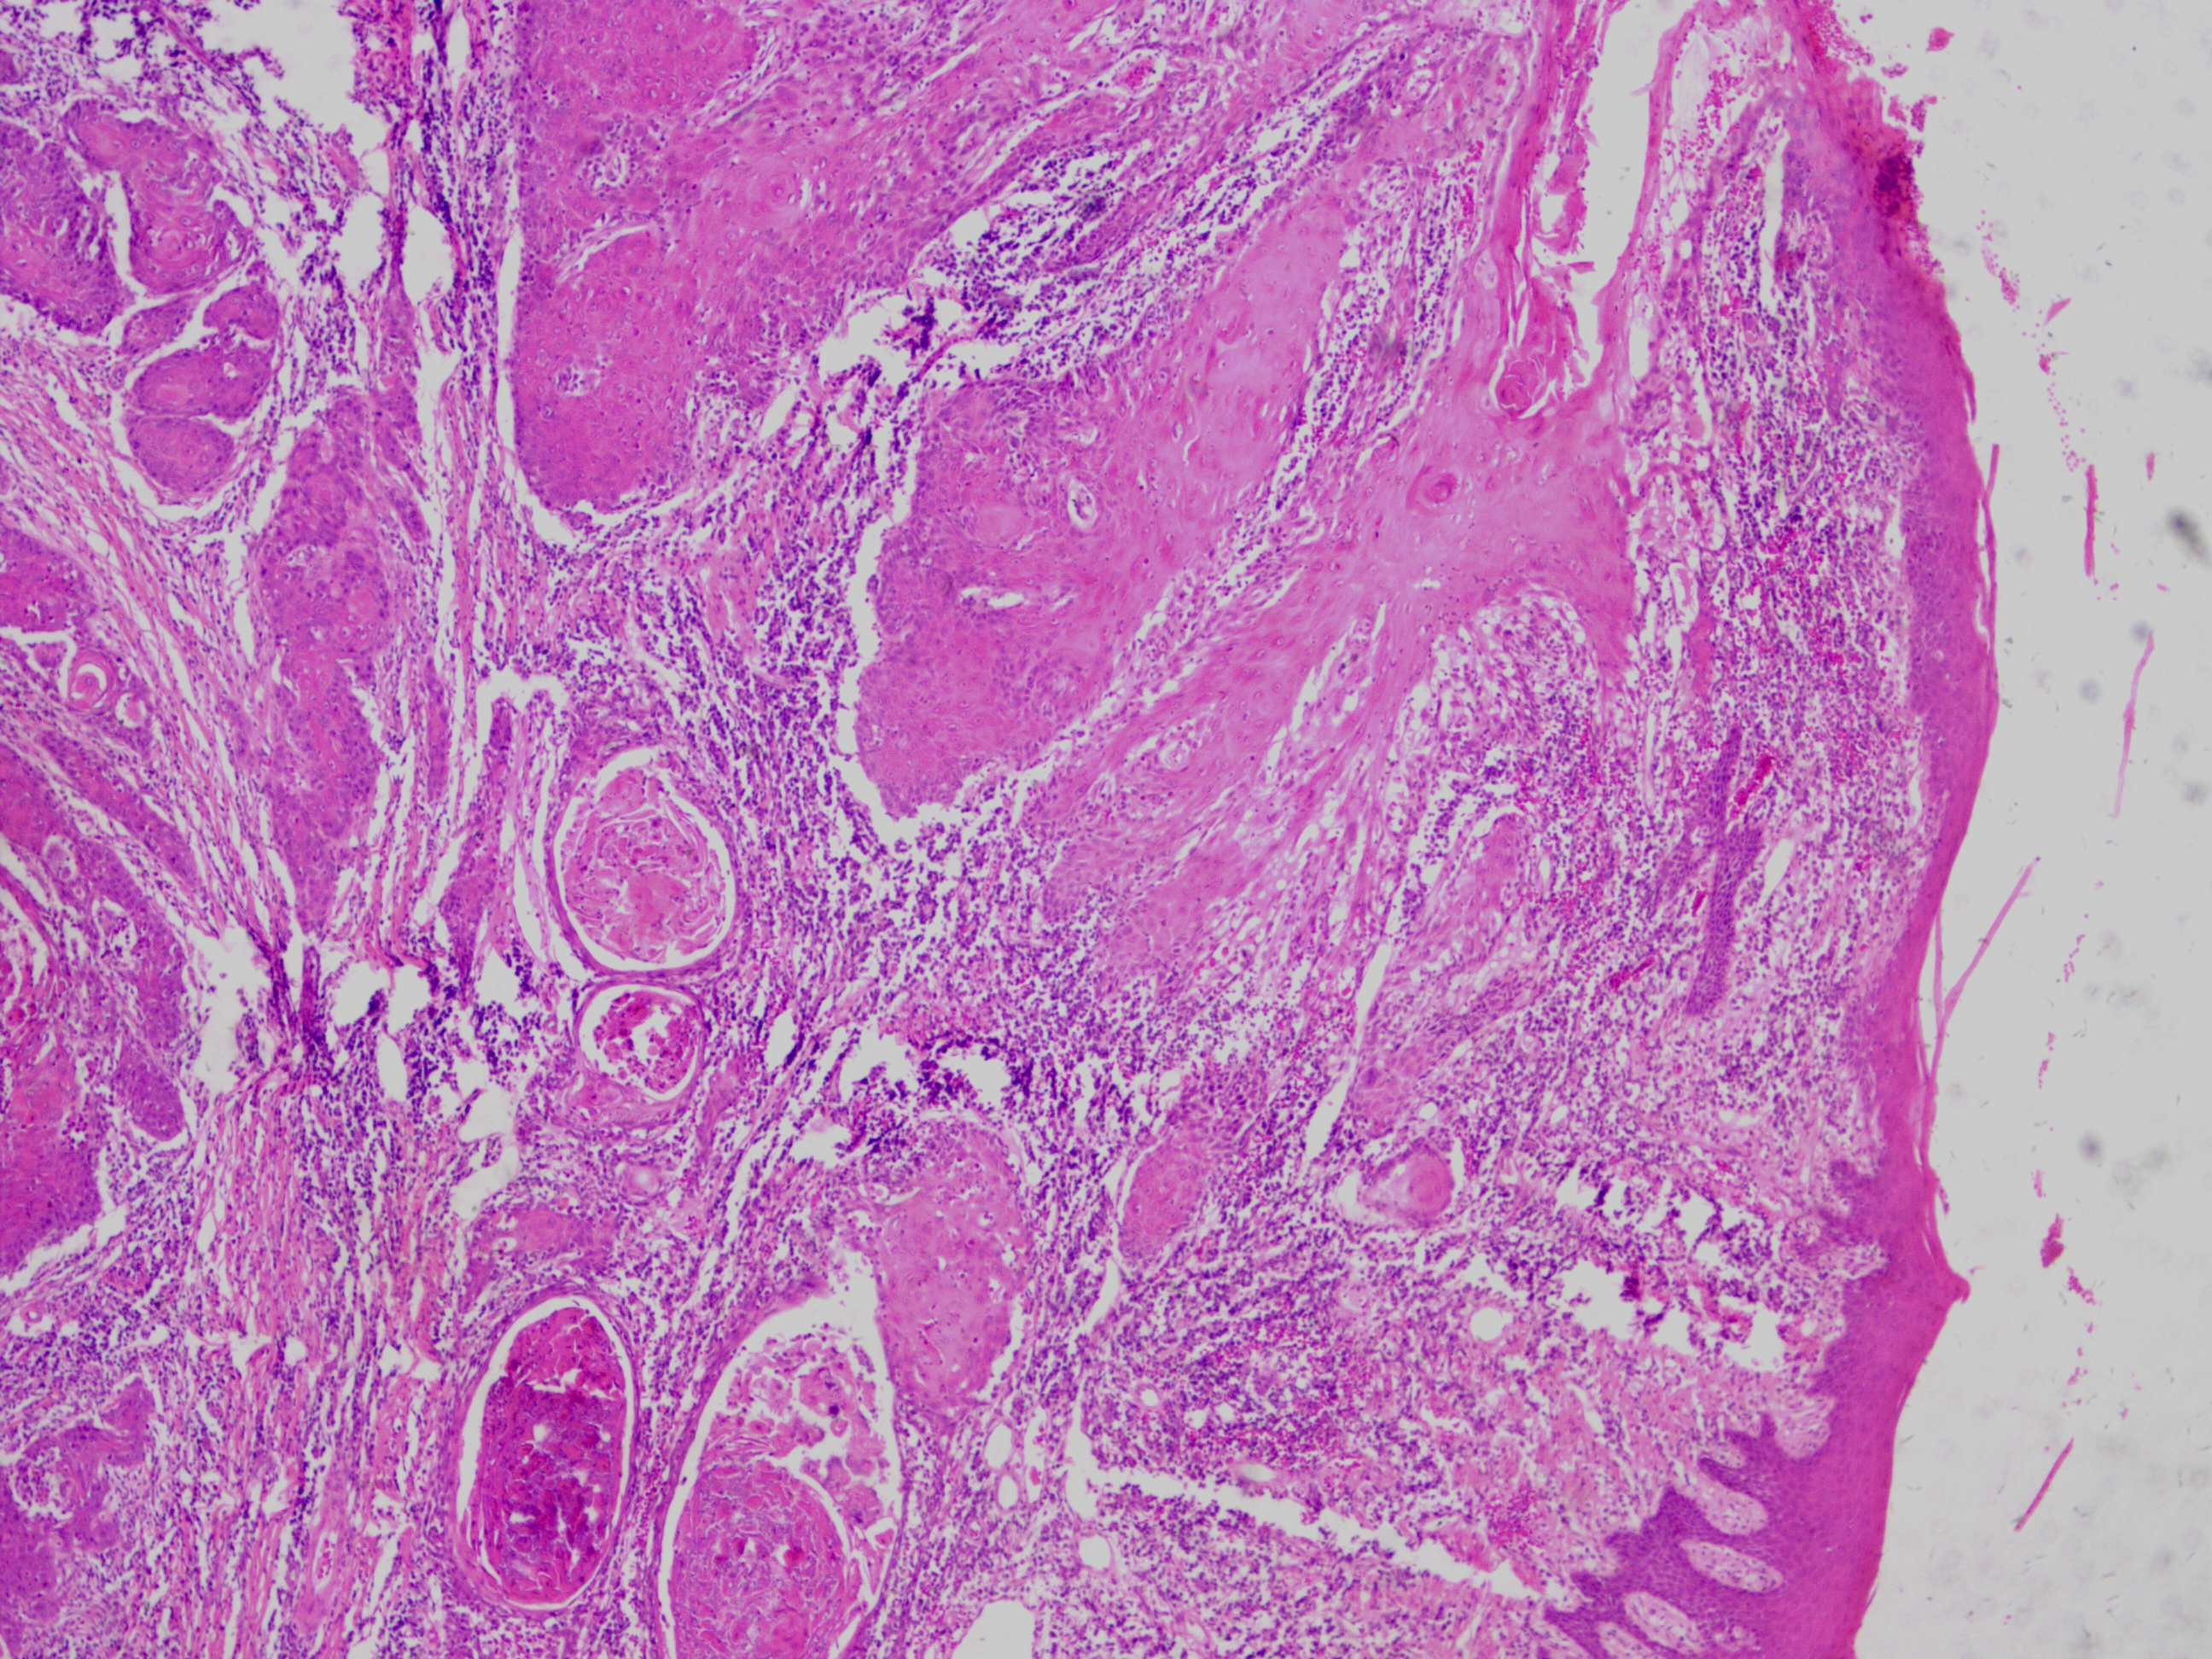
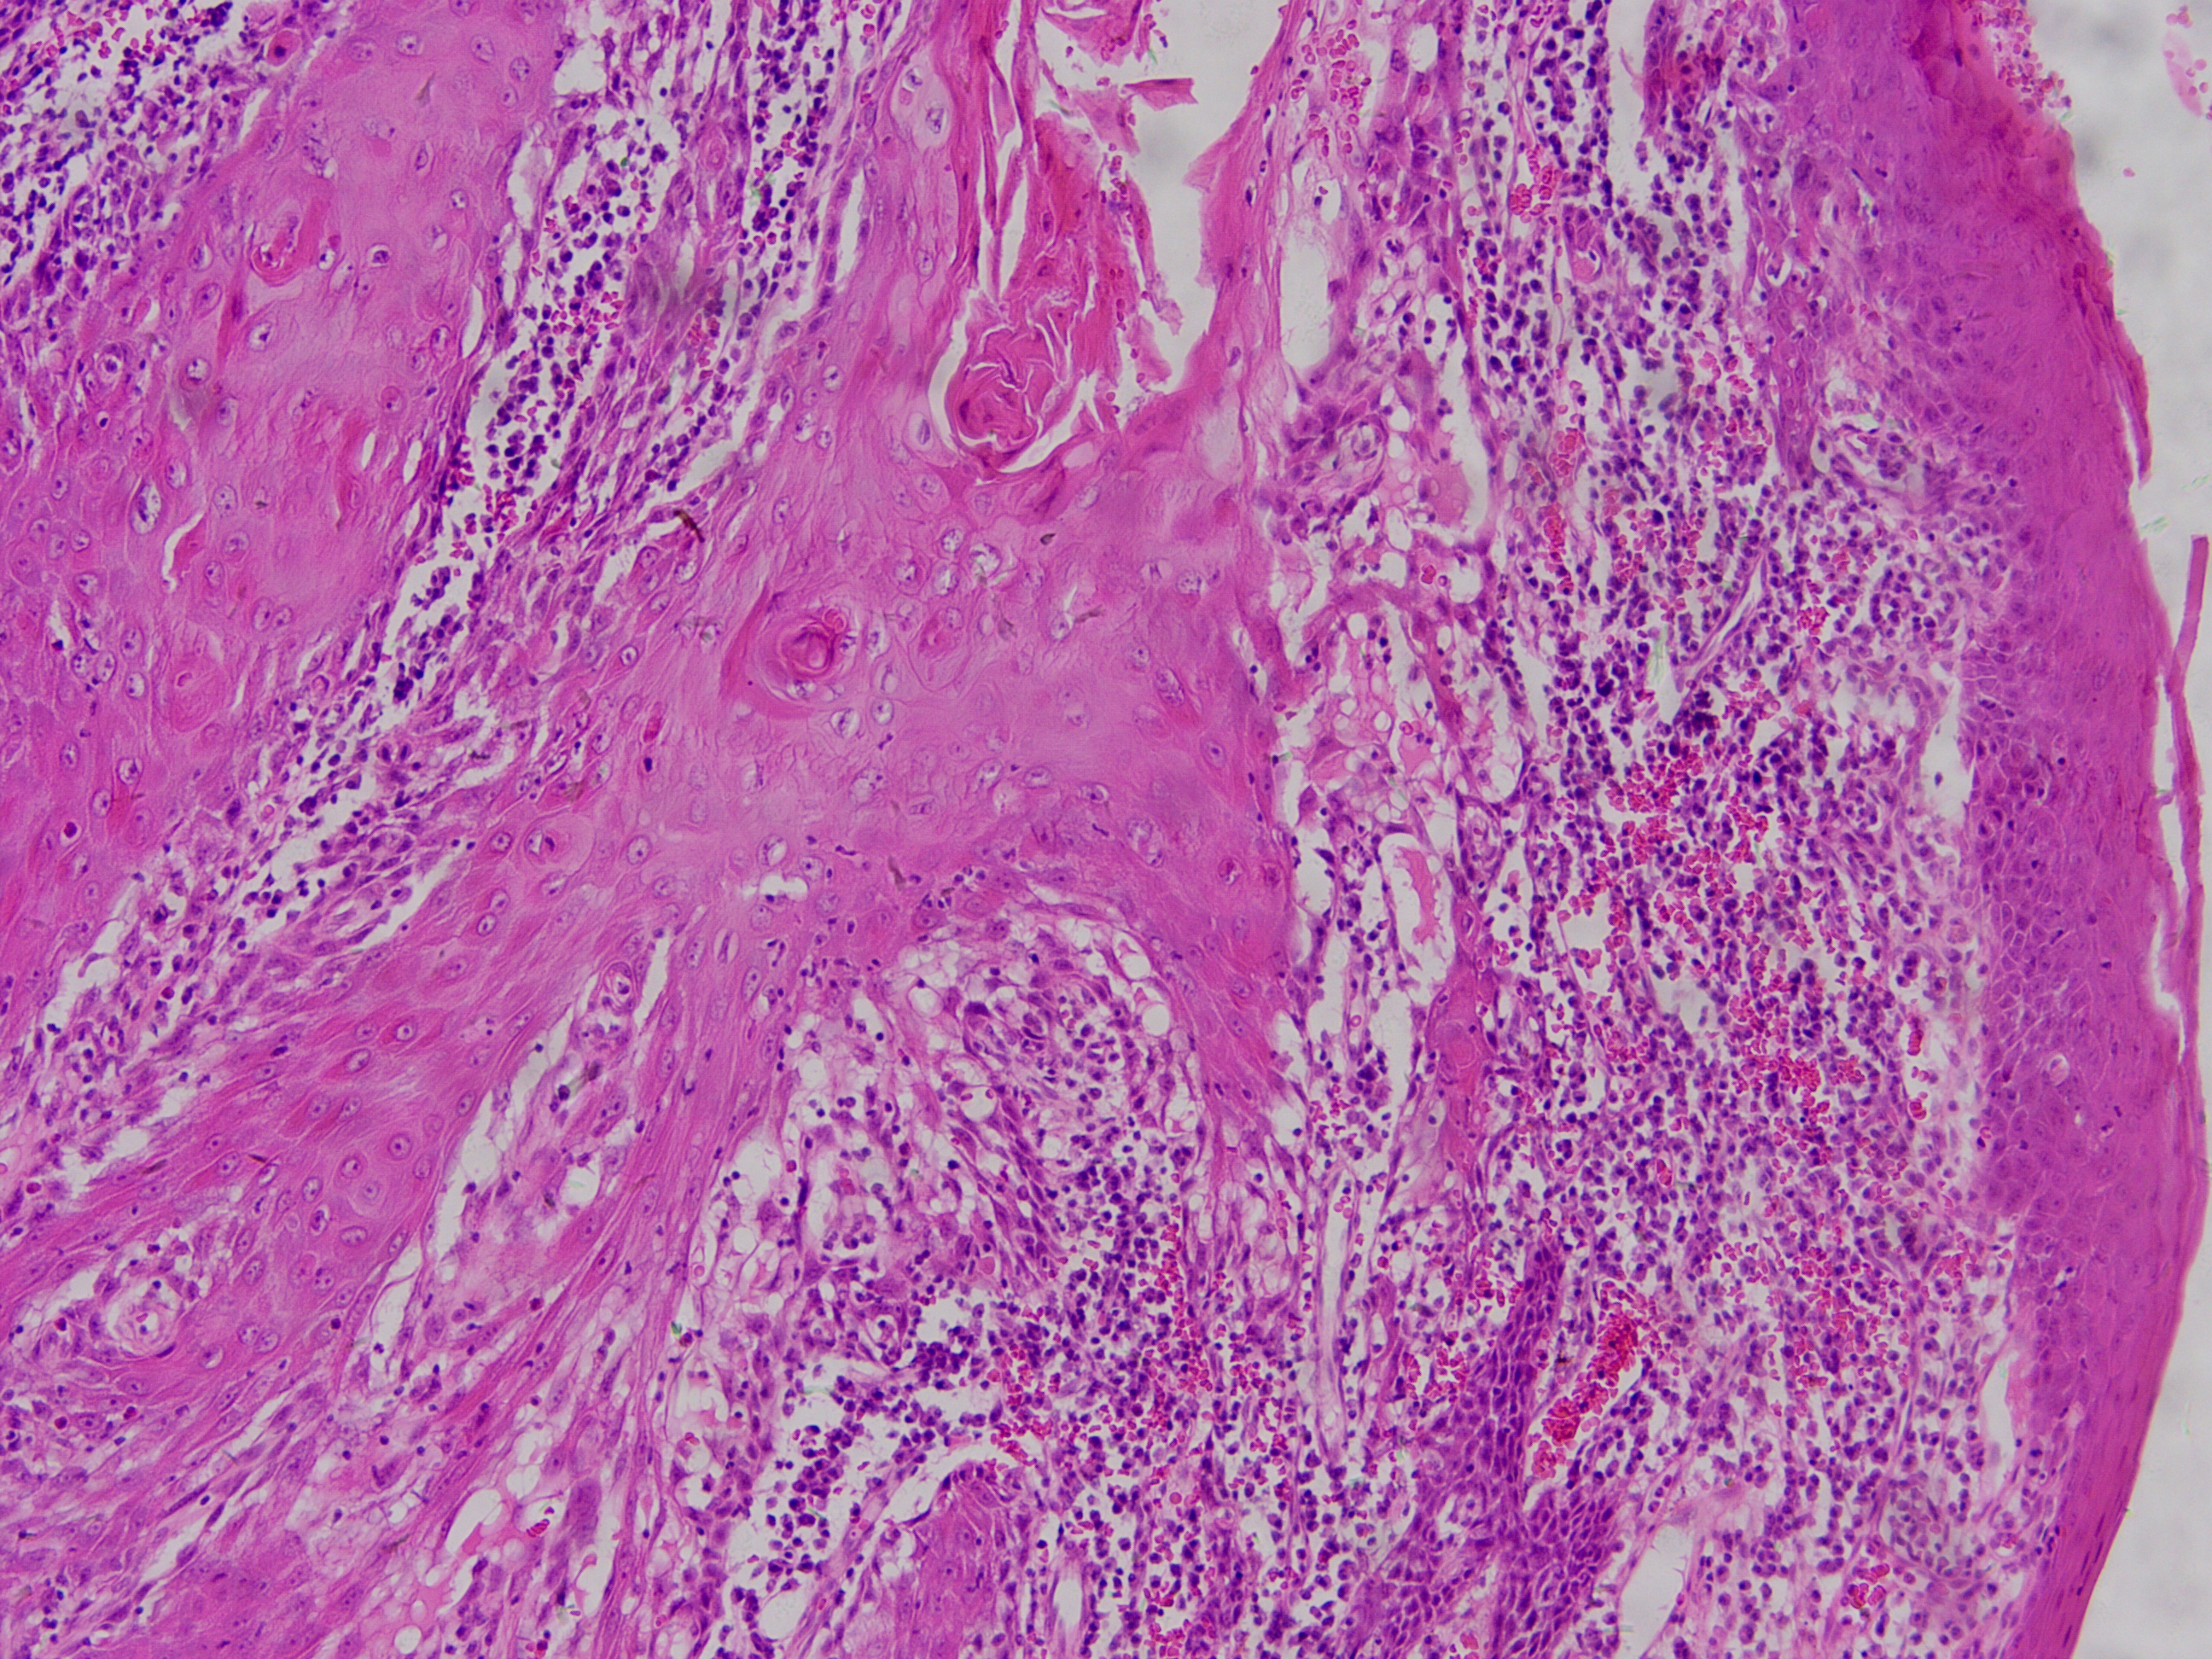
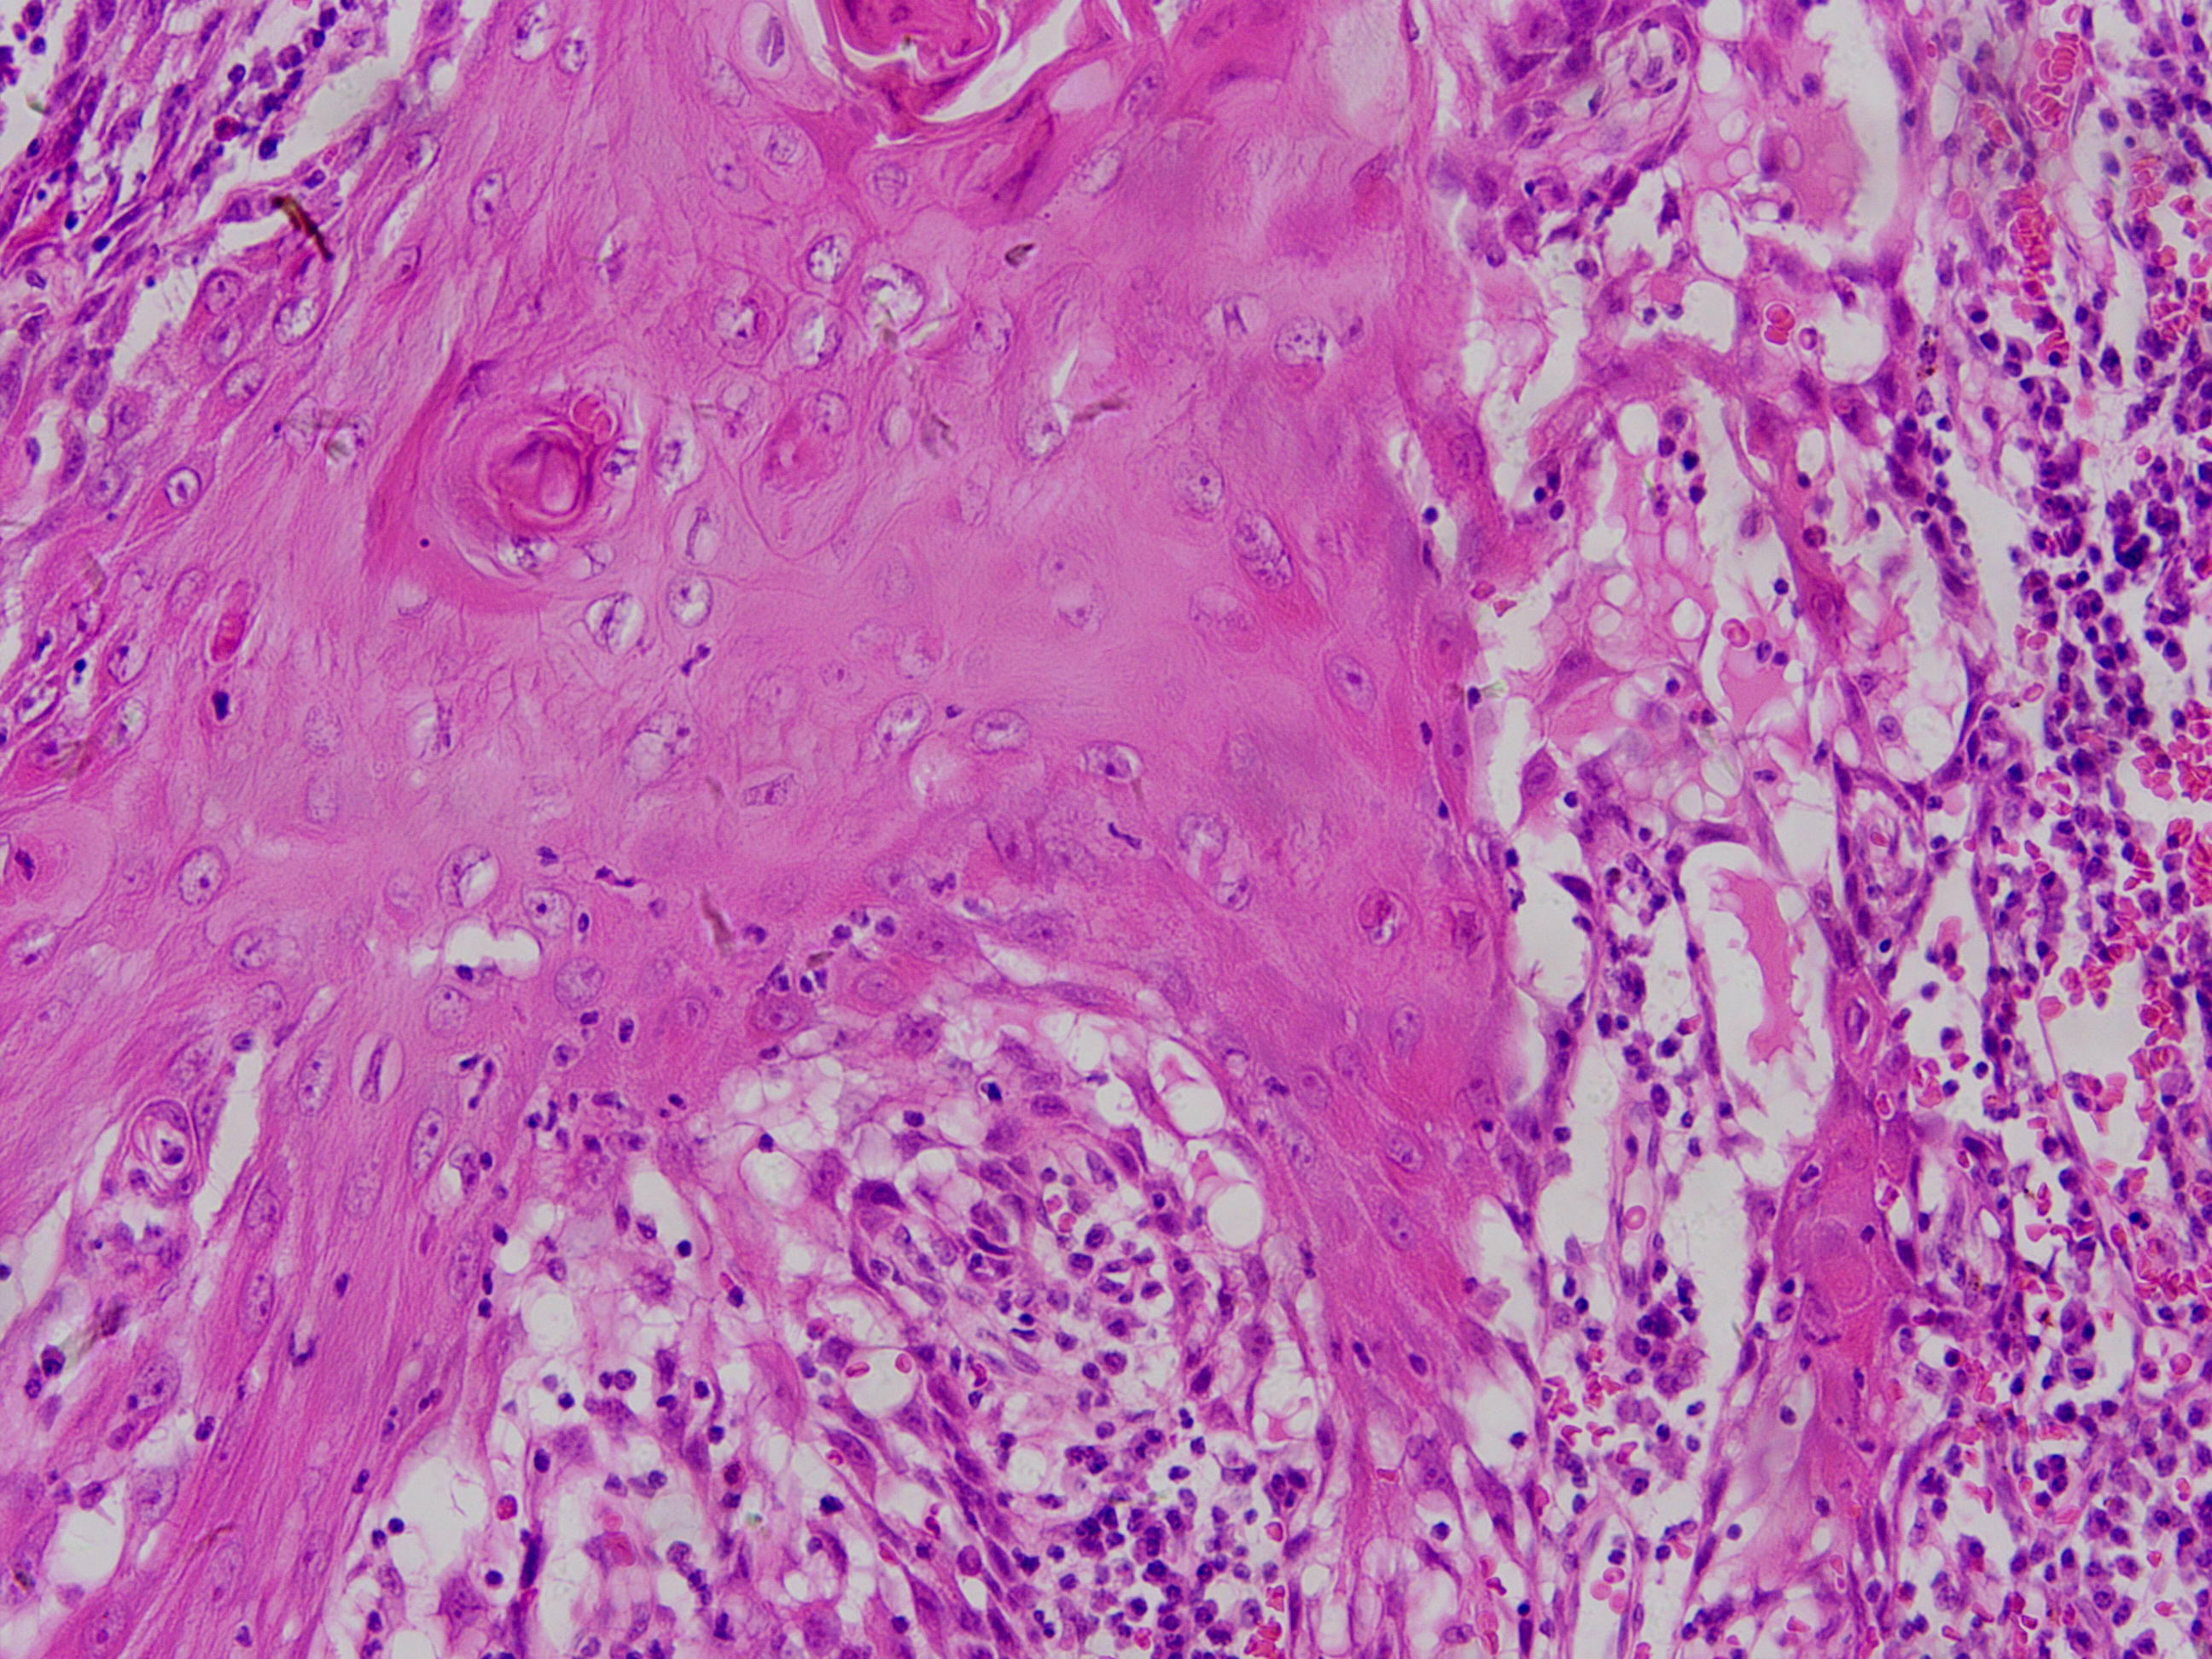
H&E section from the gingiva or jaw showing the tumor at total magnifications of 40×, 100× and 200×, in that order.
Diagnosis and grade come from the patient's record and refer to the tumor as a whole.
The diagnosis is well differentiated squamous cell carcinoma (G1).